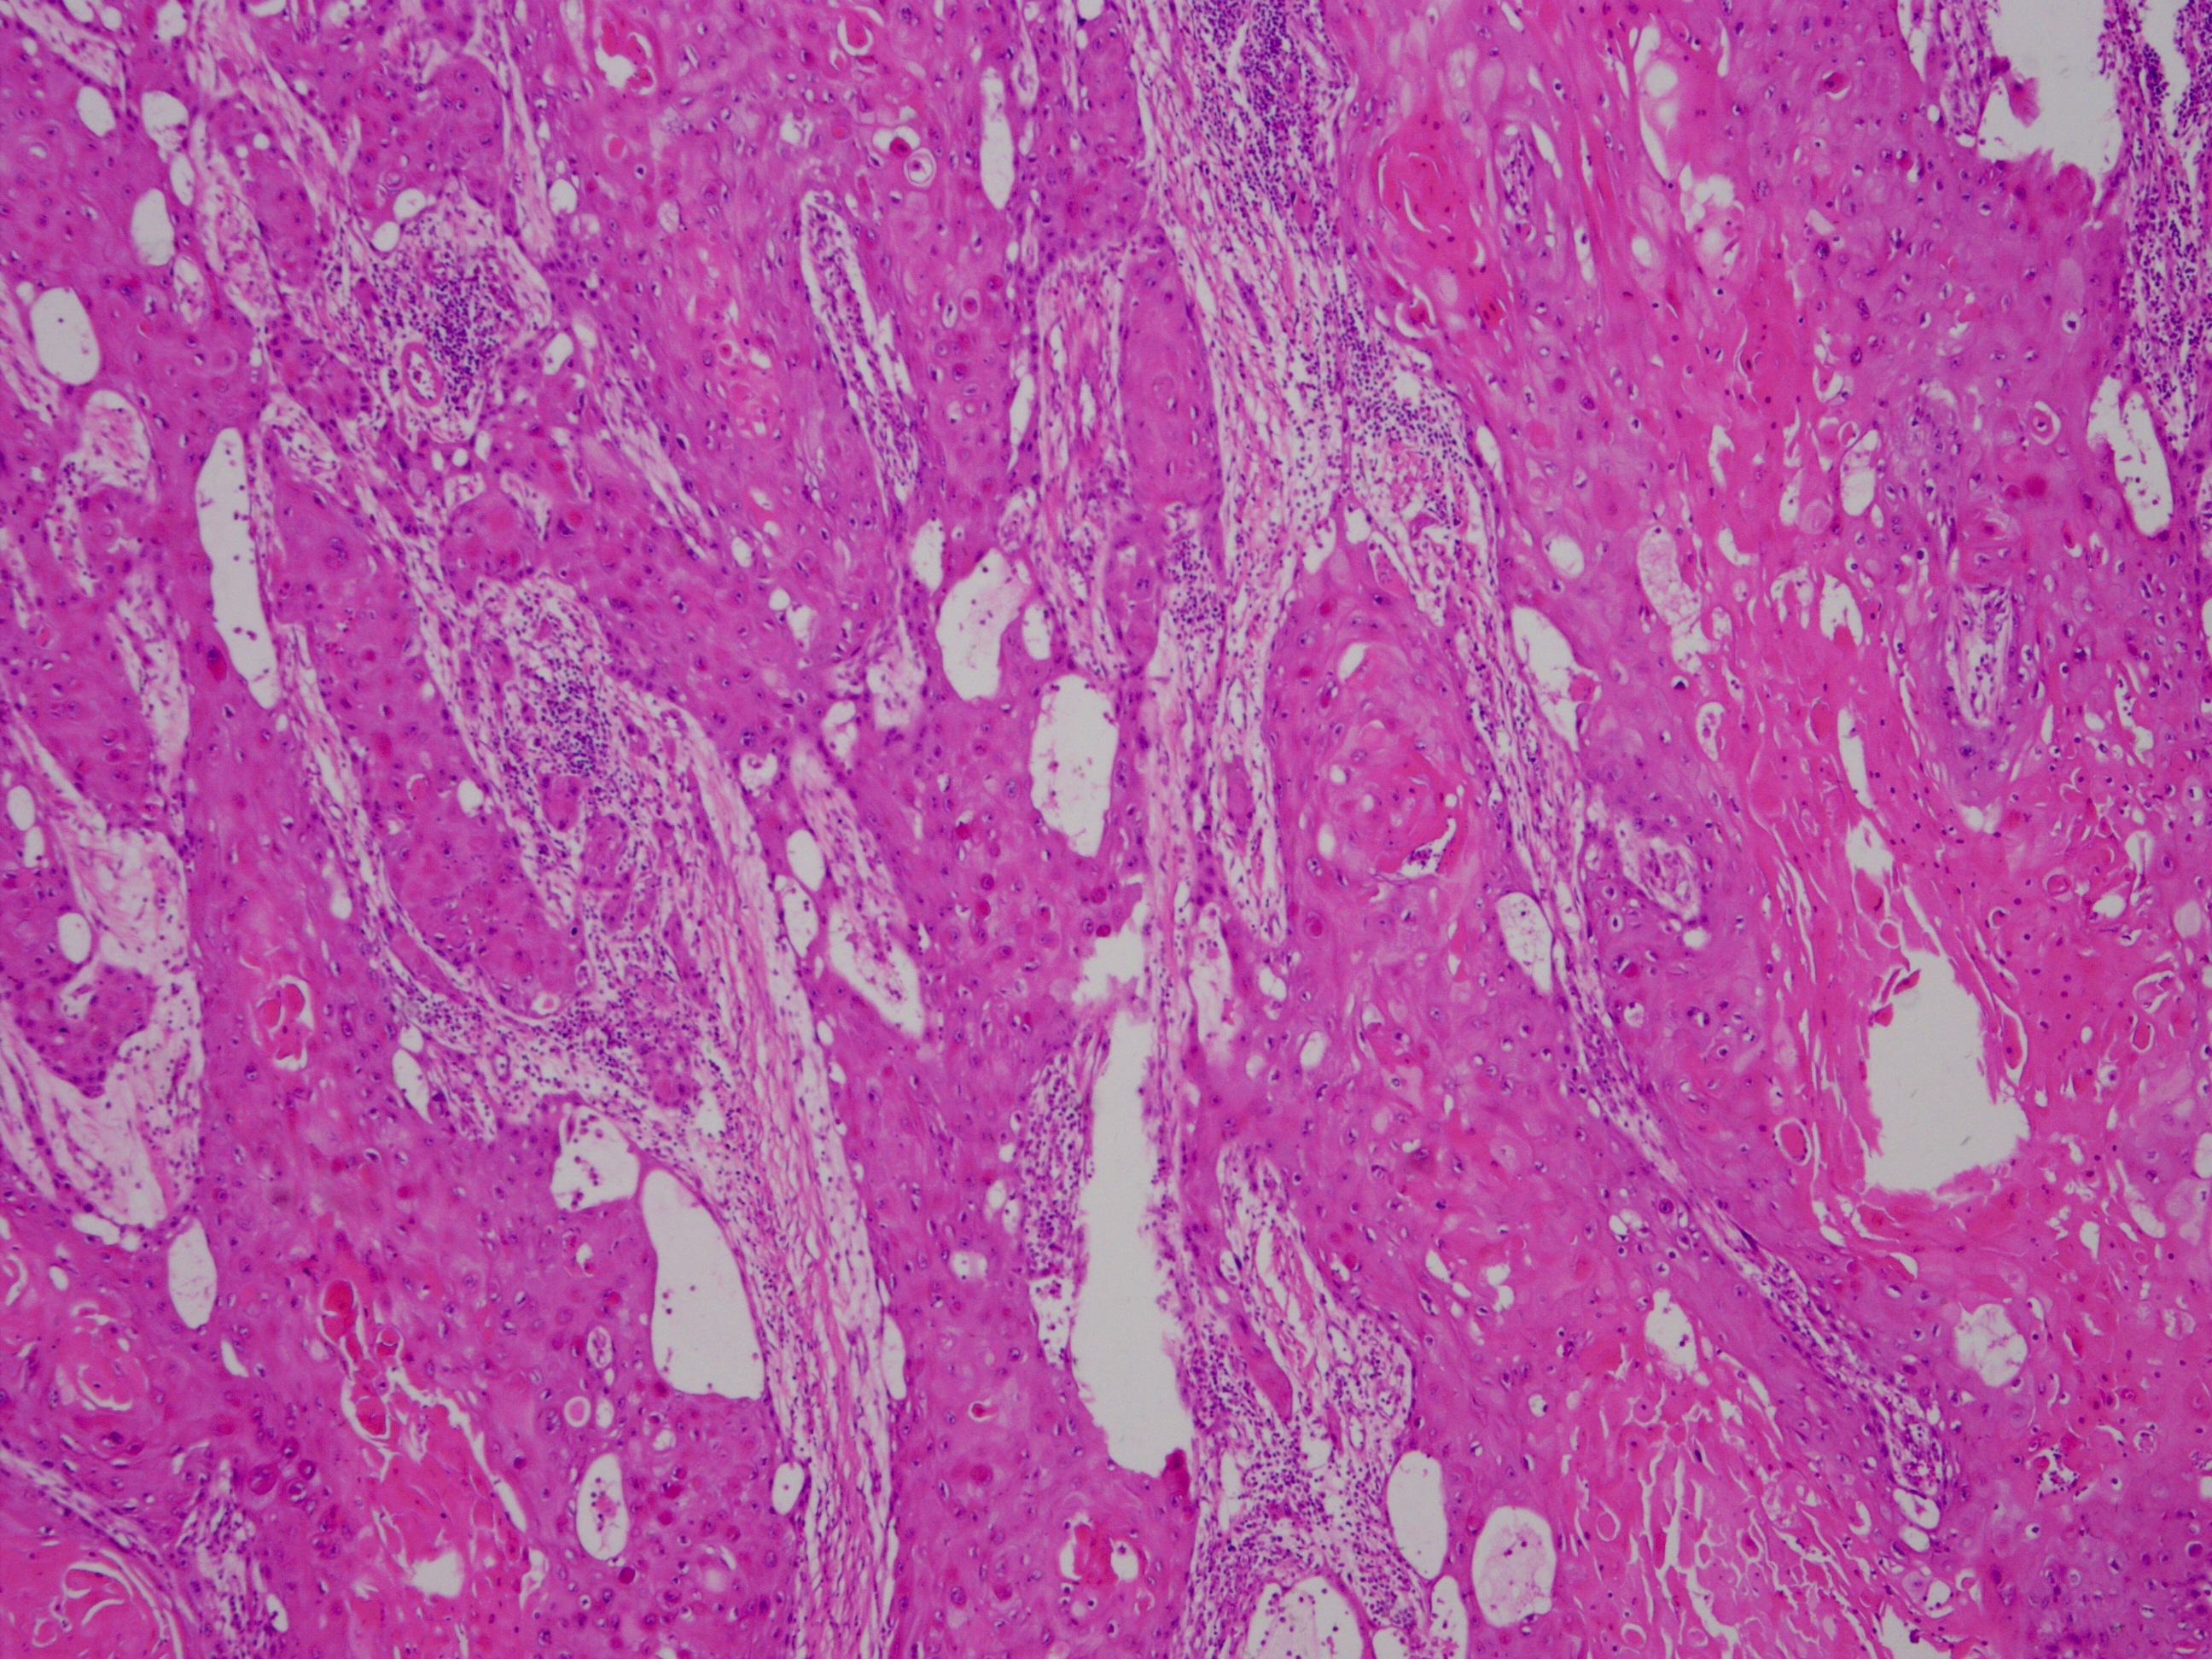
Image 1: H&E stain, 4x objective.
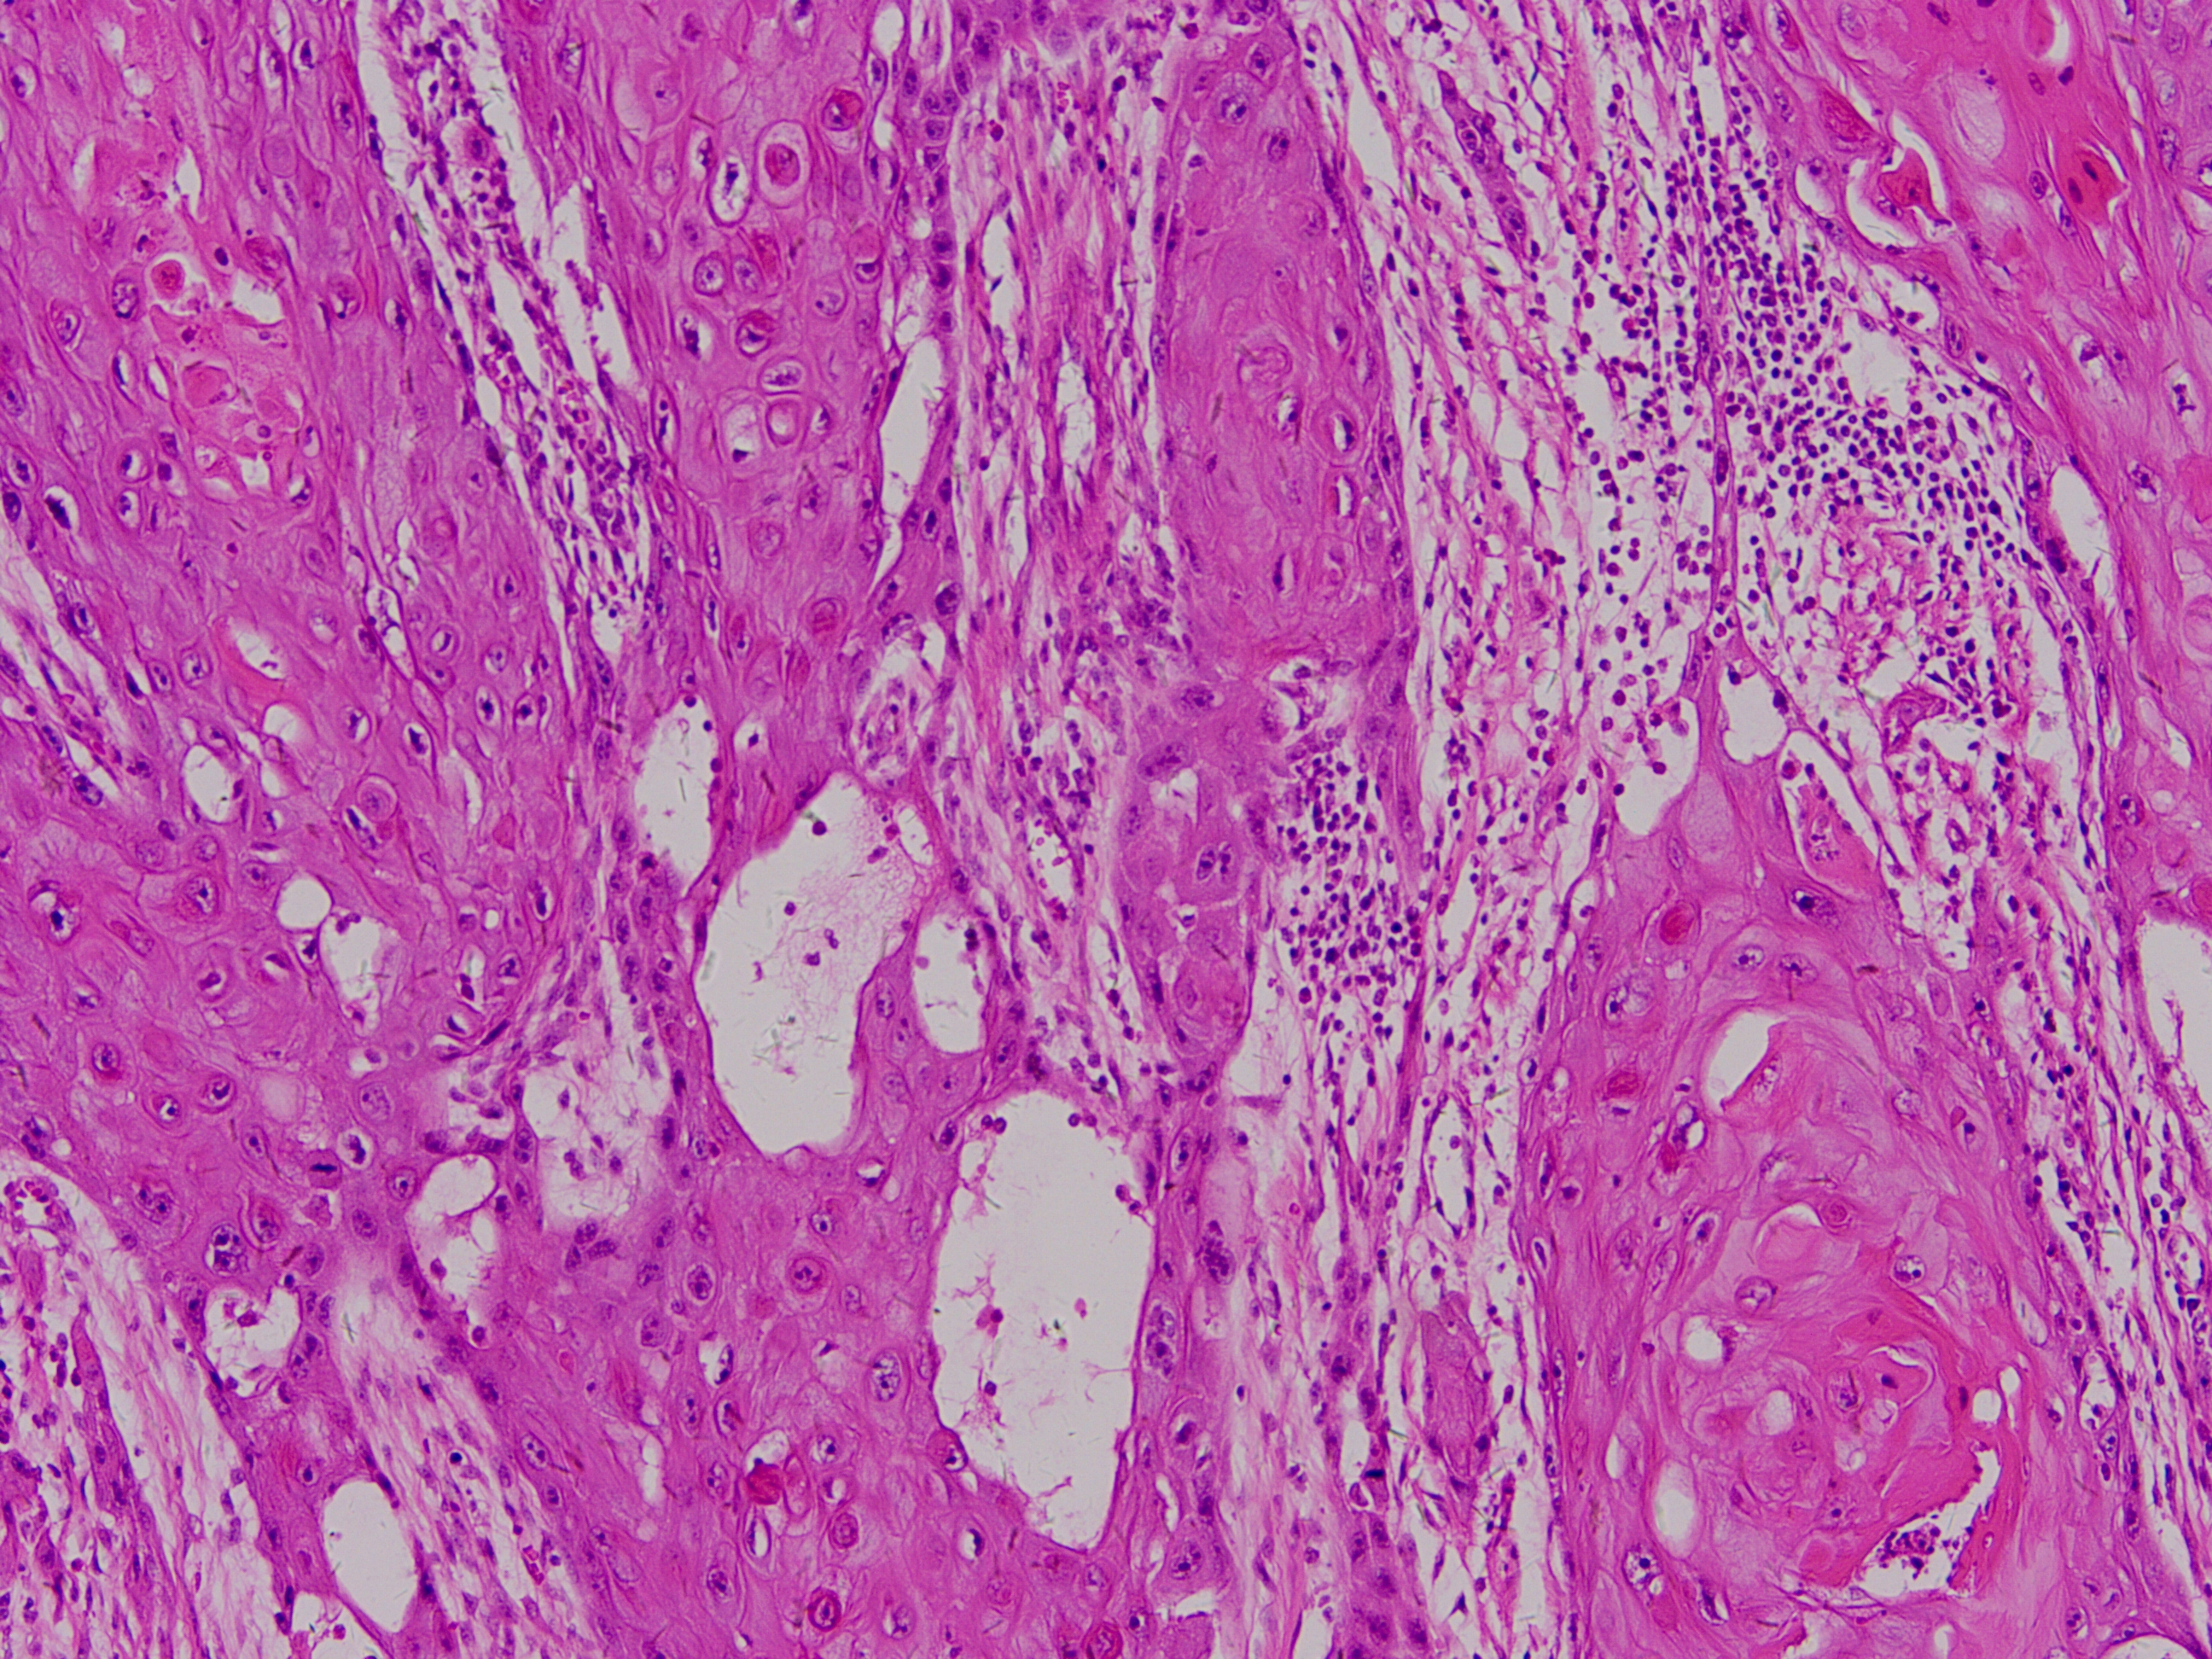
Image 2: H&E stain, 10x objective.
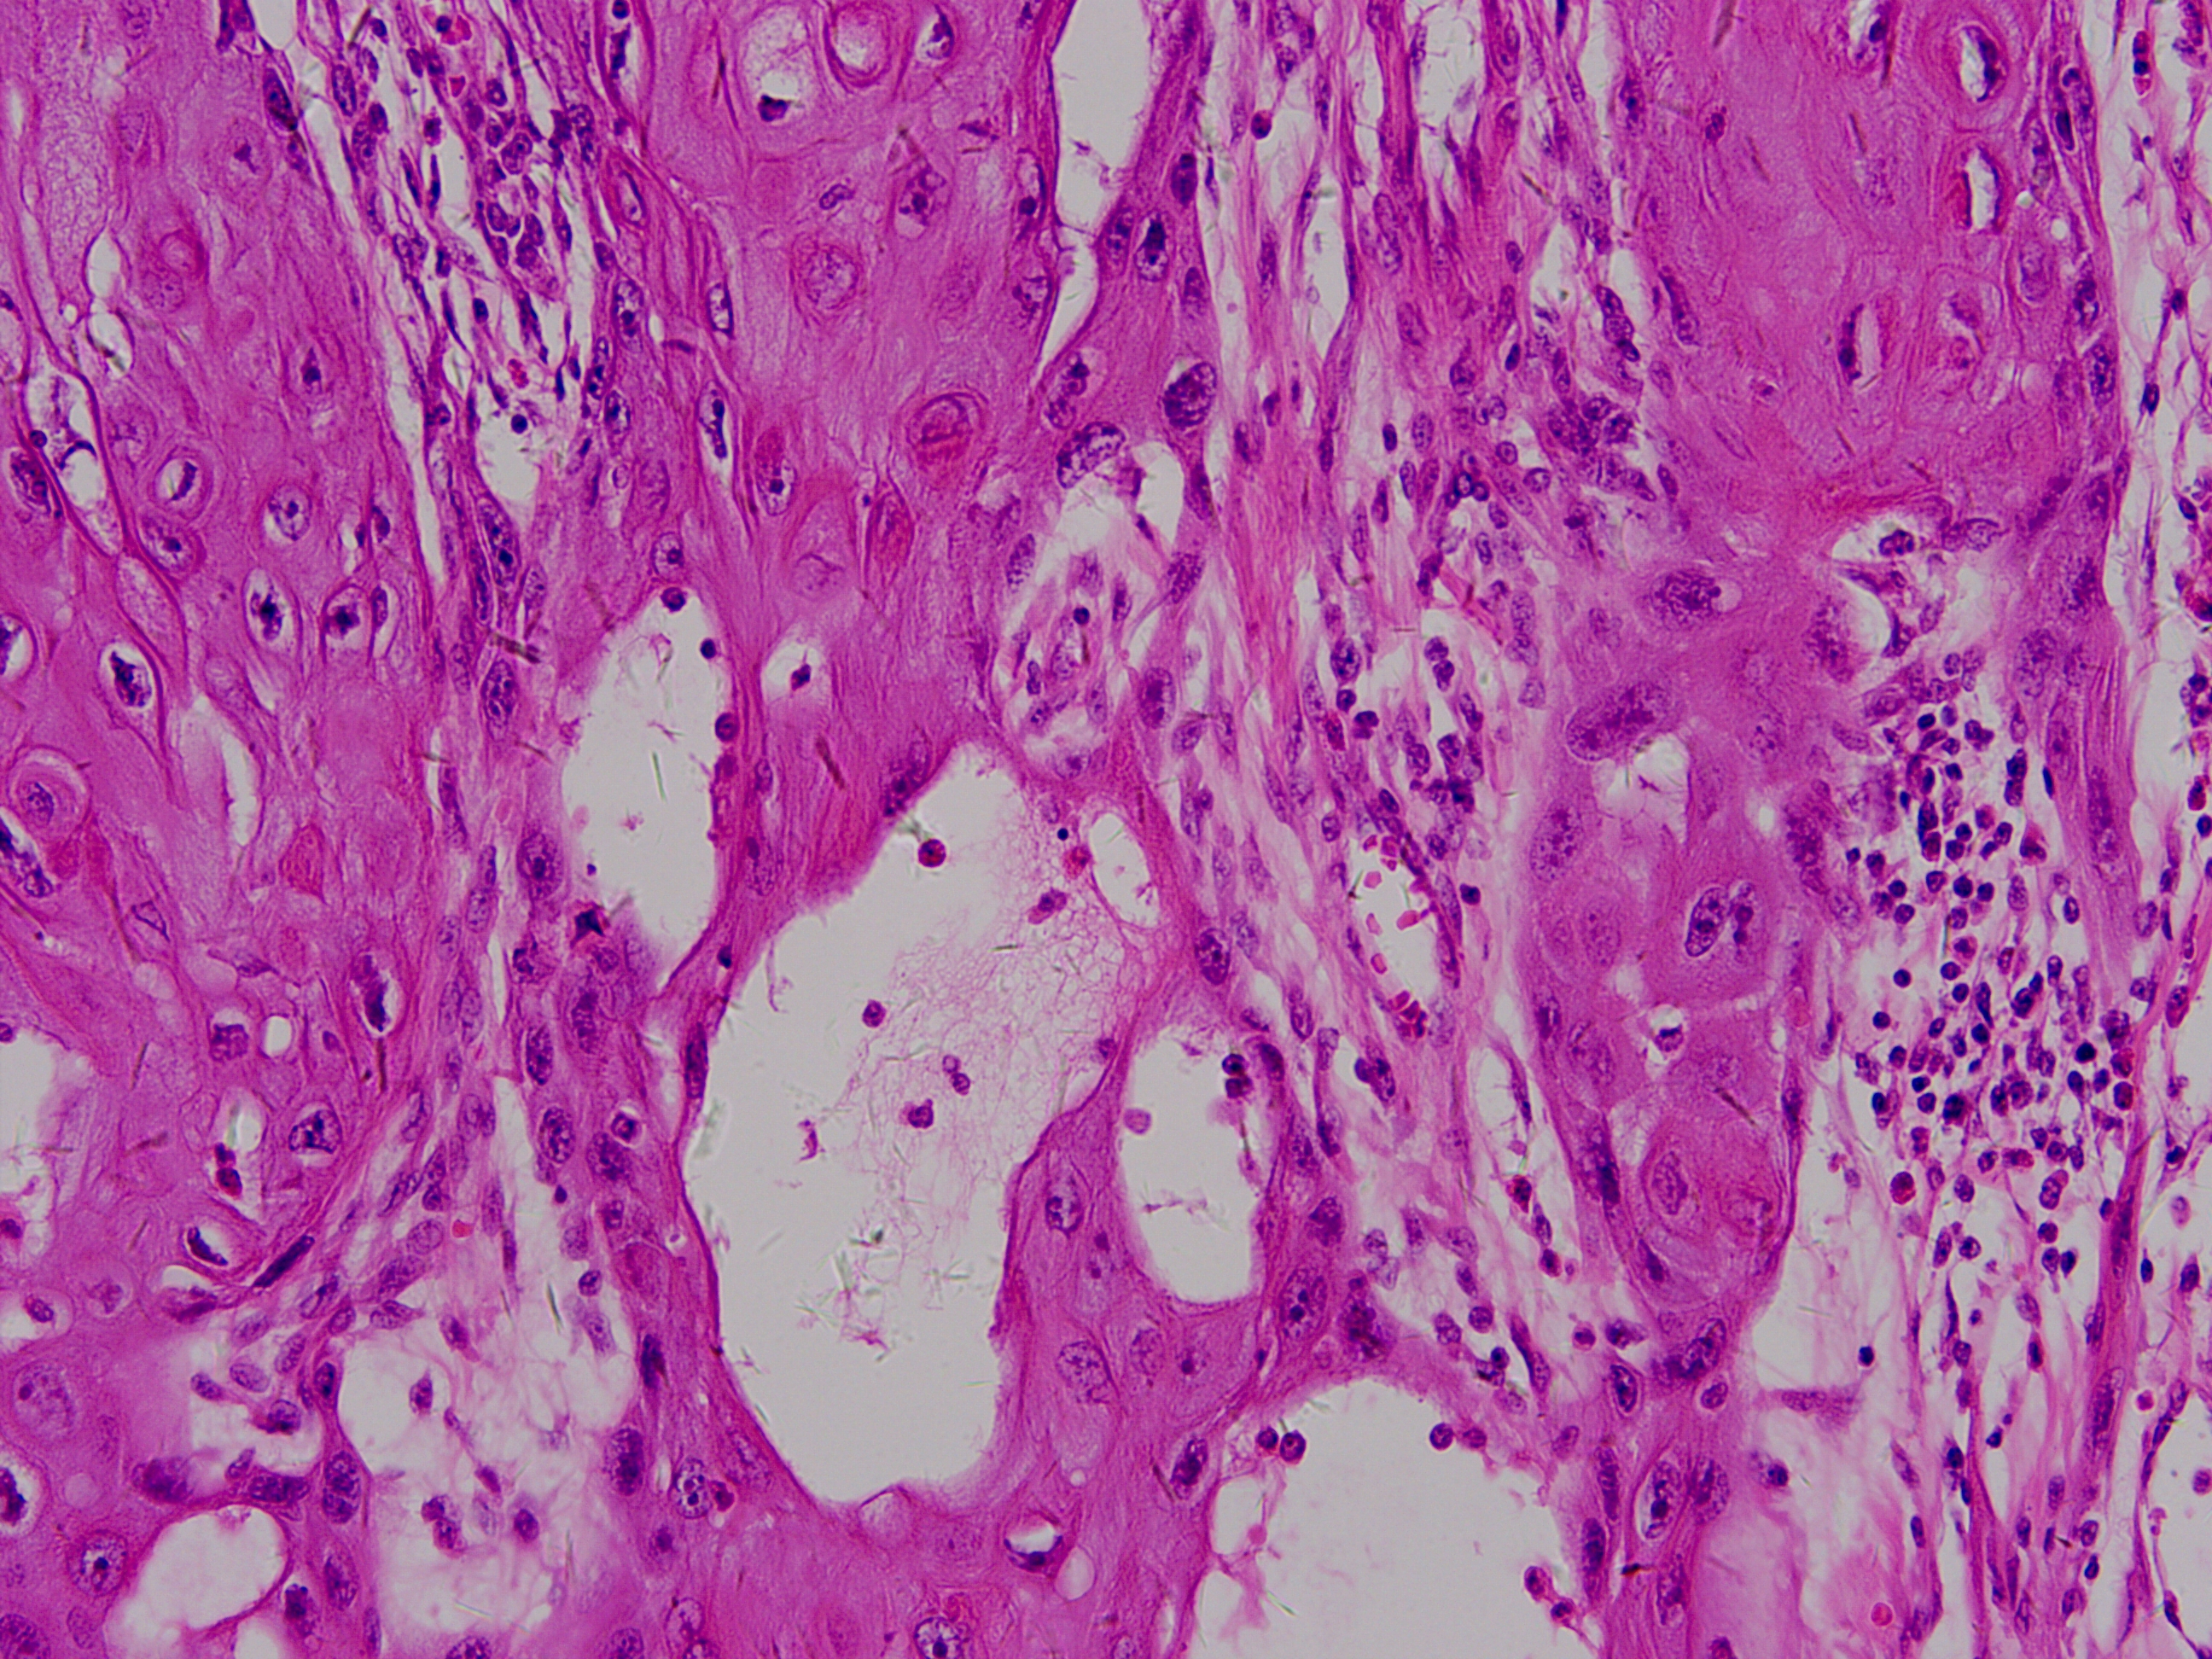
Image 3: H&E stain, 20x objective.
Light microscopy, hematoxylin and eosin stain, tissue from the tongue. In view is the tumor core.
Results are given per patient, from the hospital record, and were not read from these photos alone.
Pathology gave a diagnosis of well differentiated oral squamous cell carcinoma. The record does not list vascular invasion, perineural invasion (PNI) or lymph node metastasis. The resection margin was negative.